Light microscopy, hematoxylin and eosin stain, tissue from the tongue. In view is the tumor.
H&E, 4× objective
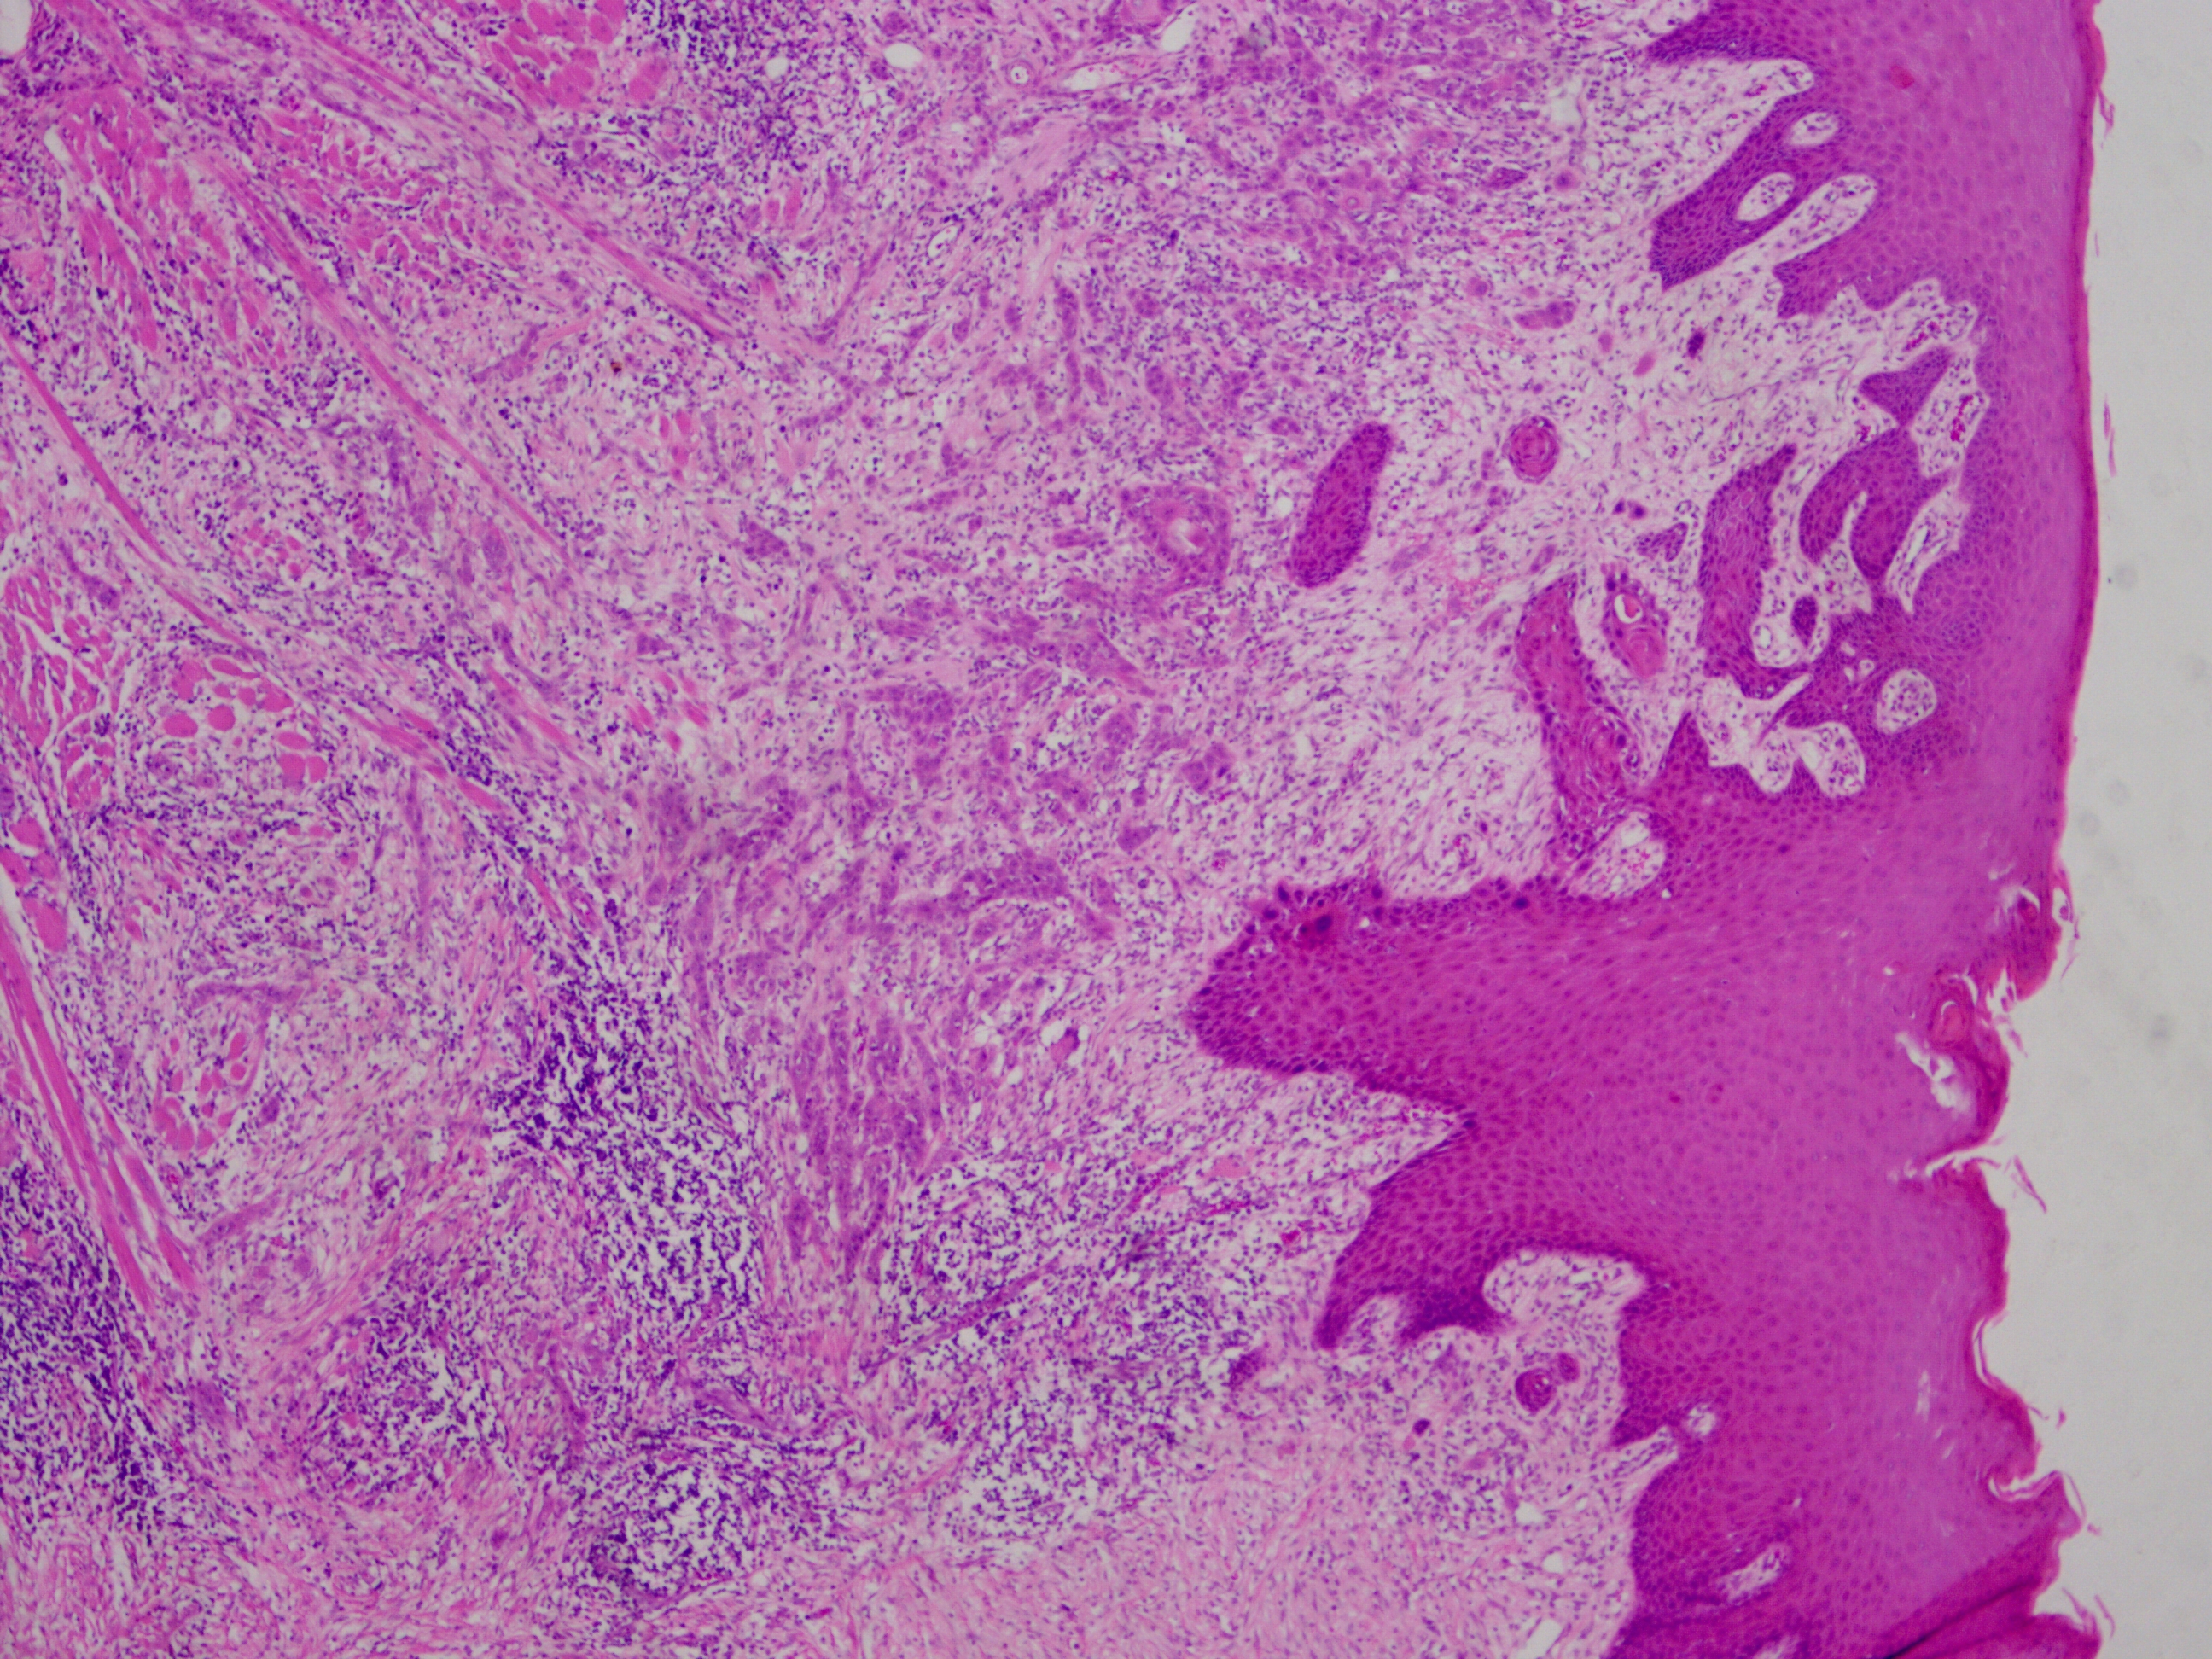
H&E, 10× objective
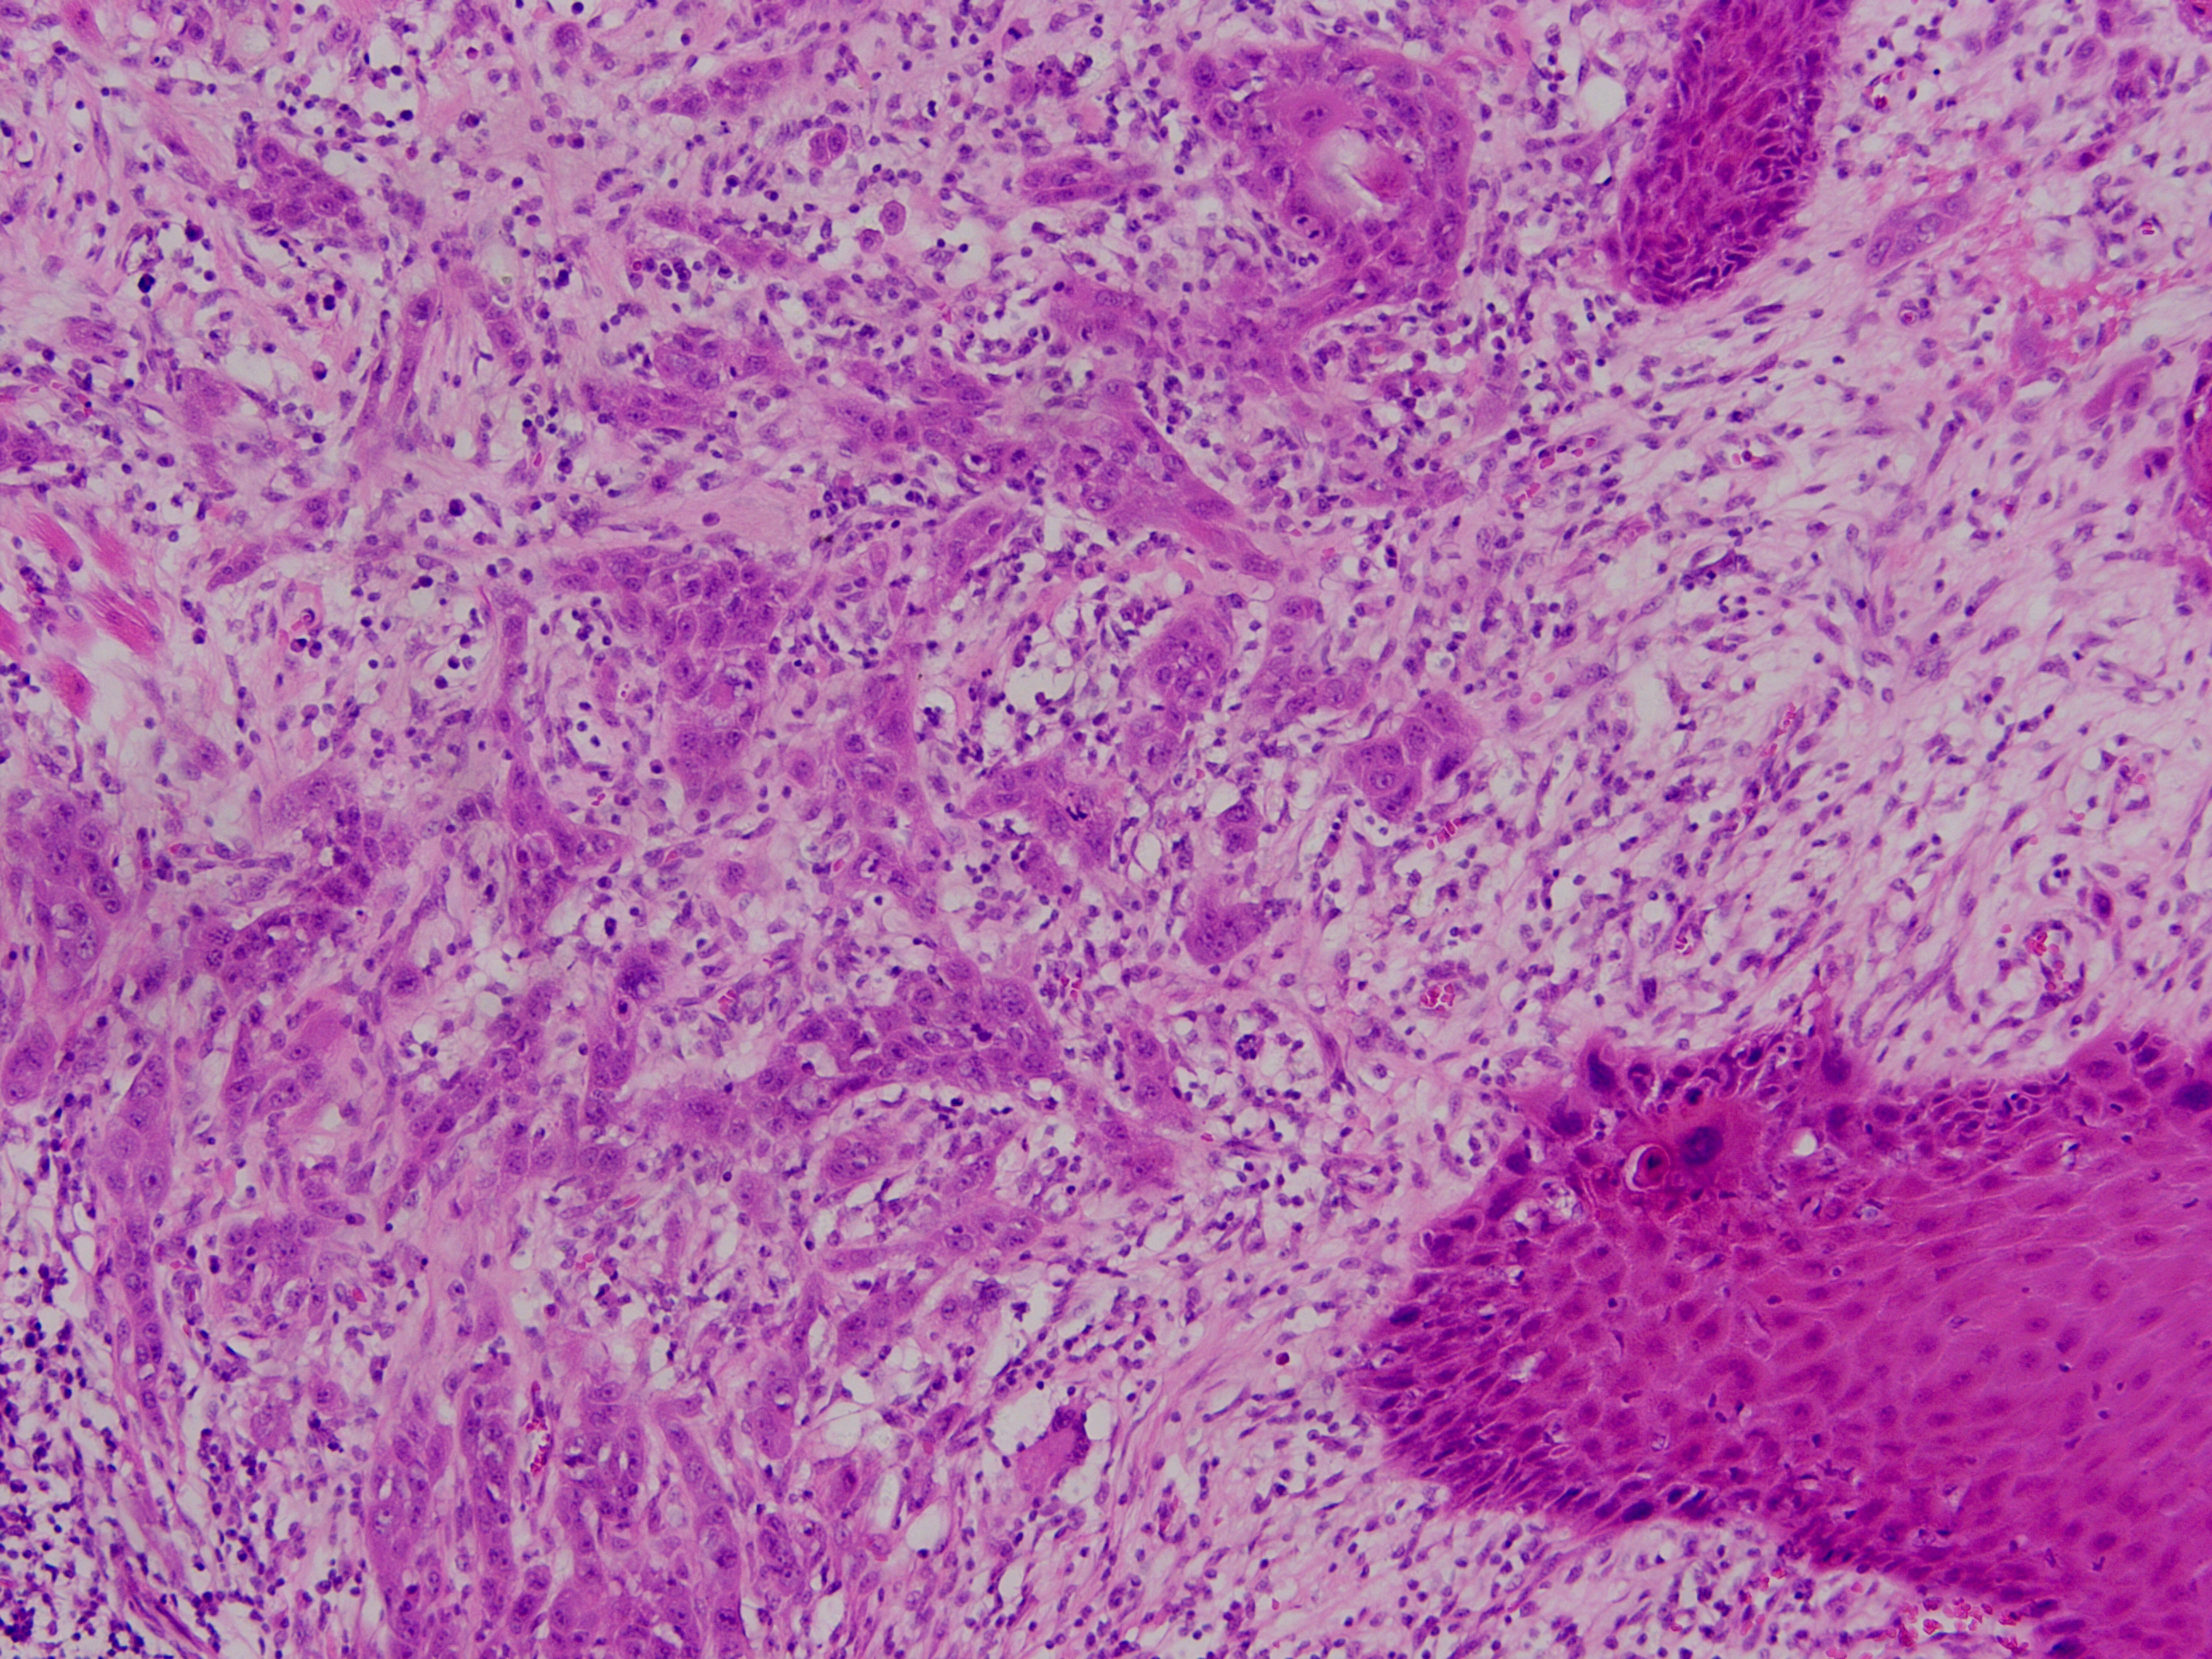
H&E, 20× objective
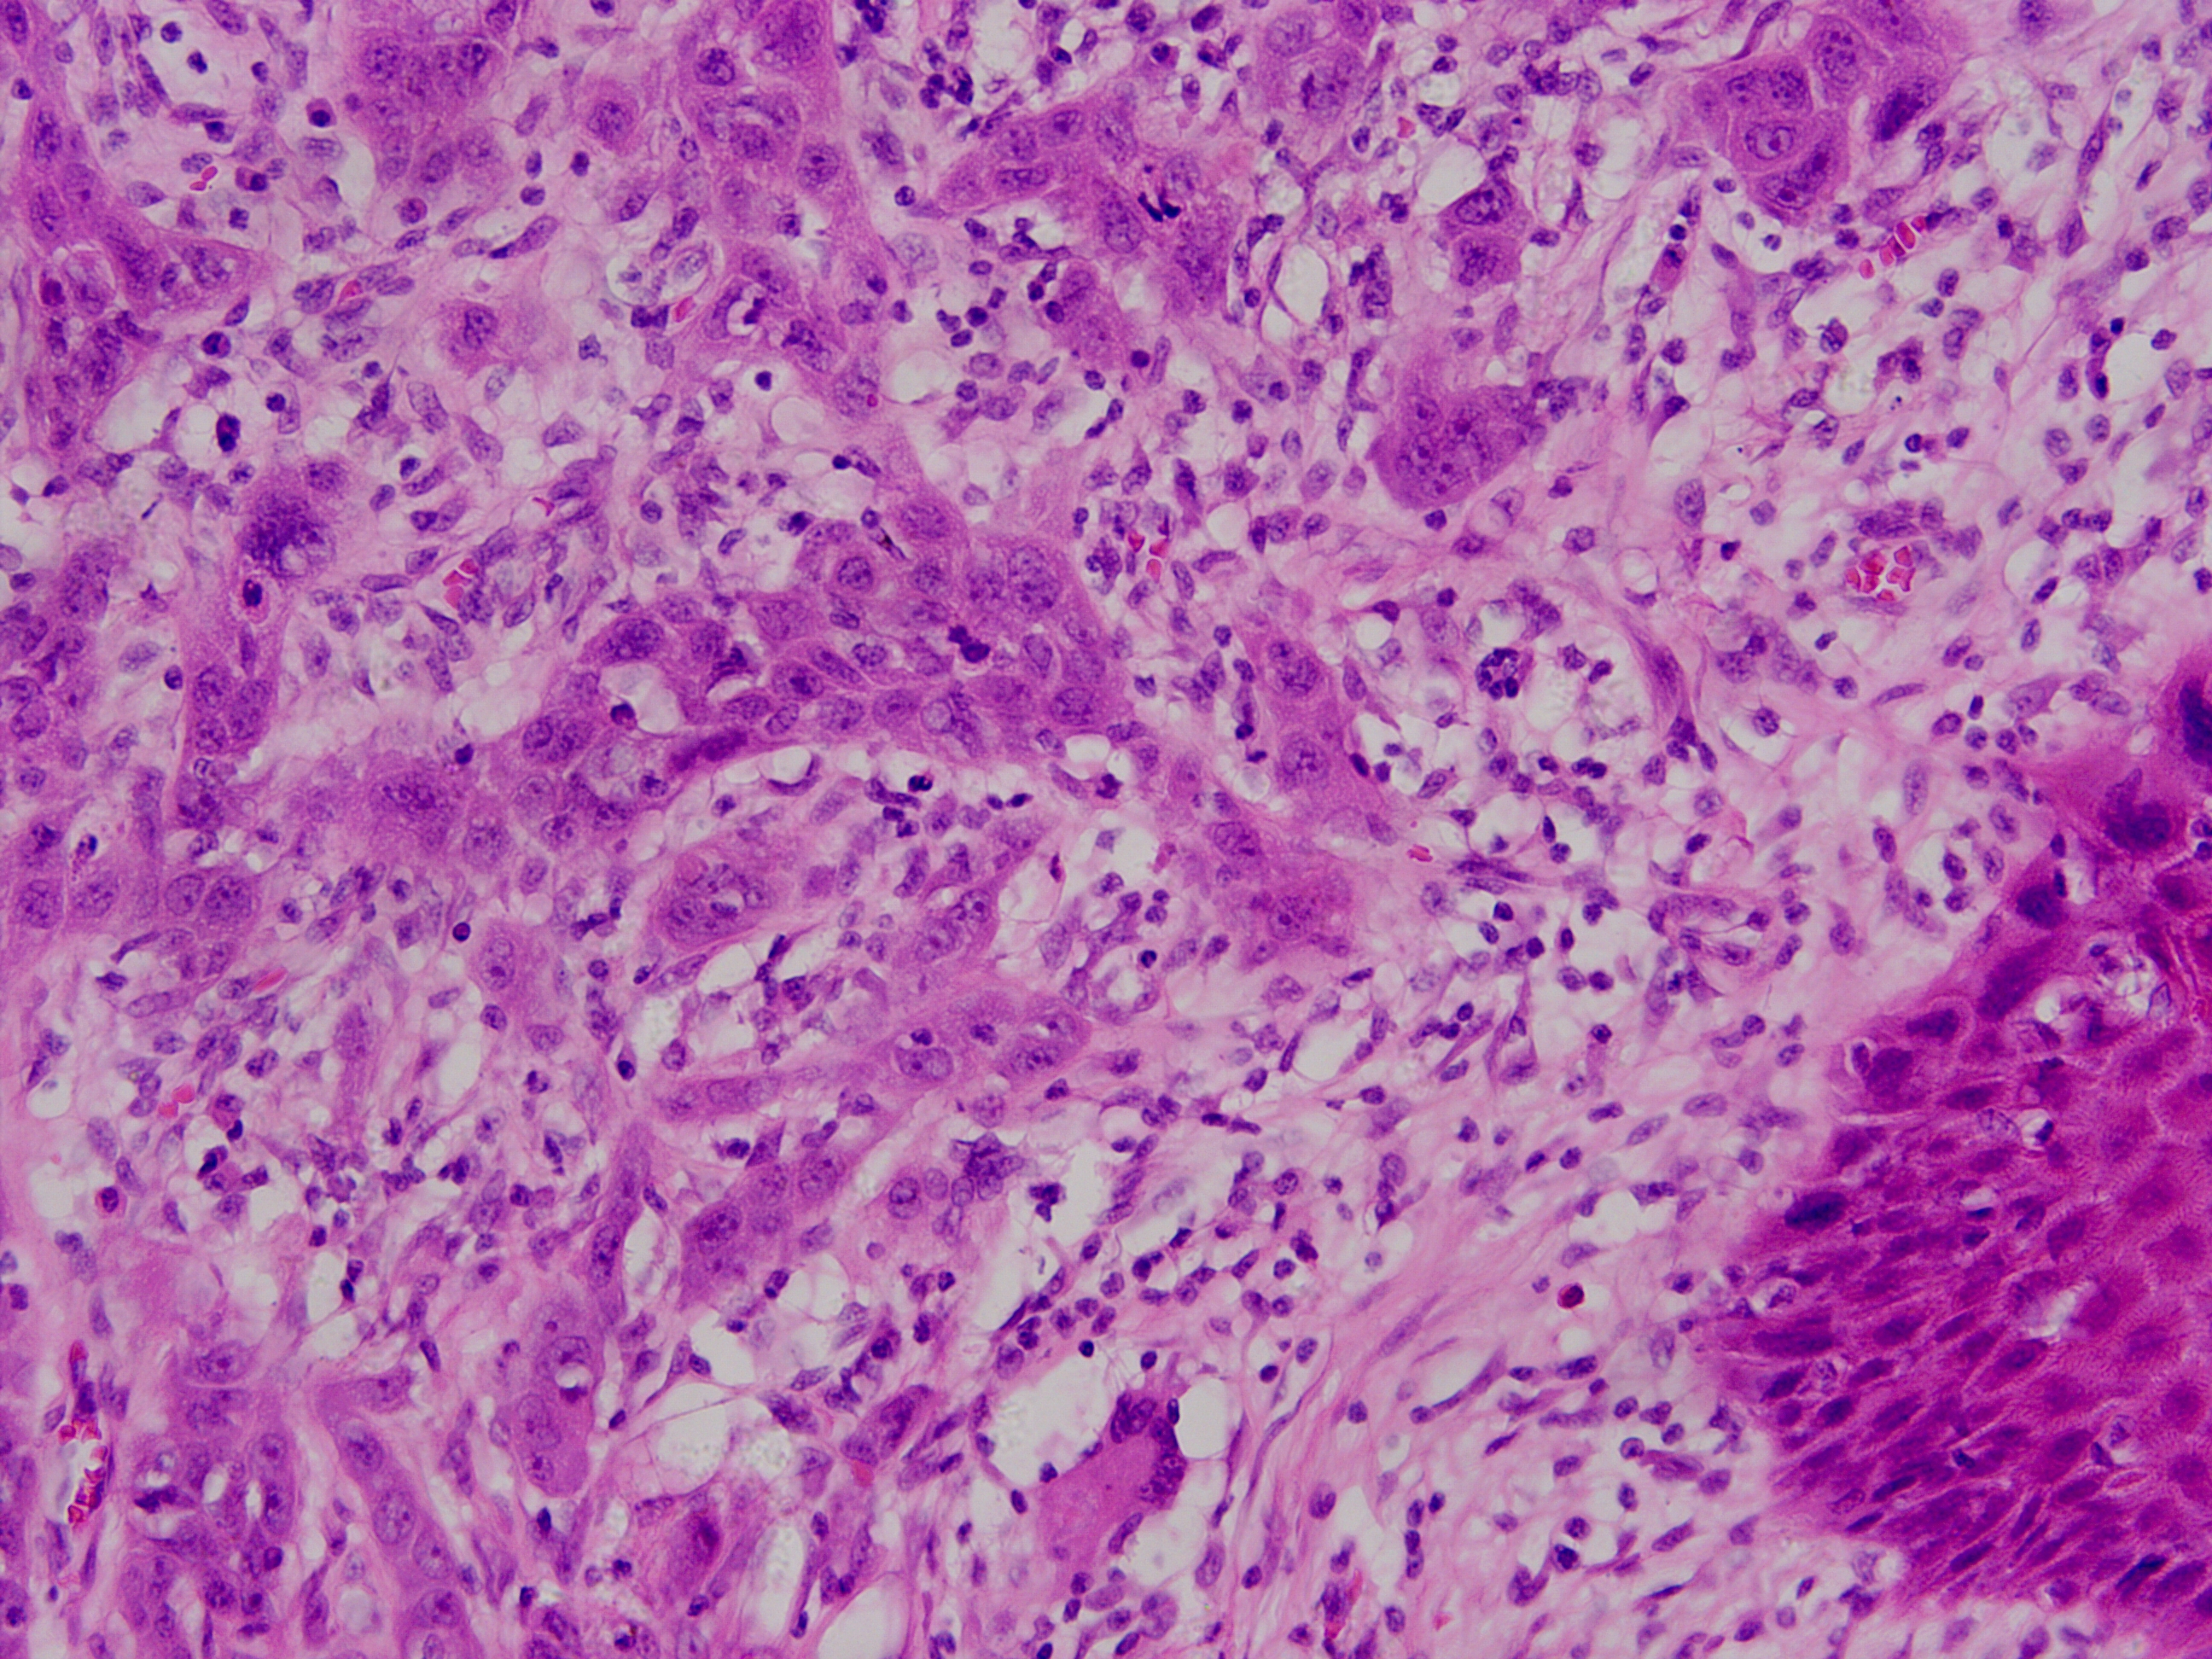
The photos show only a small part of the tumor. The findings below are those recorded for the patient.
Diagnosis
Moderately differentiated squamous cell carcinoma of the tongue.
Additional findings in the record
The record shows no vascular invasion, perineural invasion or lymph node metastasis. The resection margin was recorded as negative.